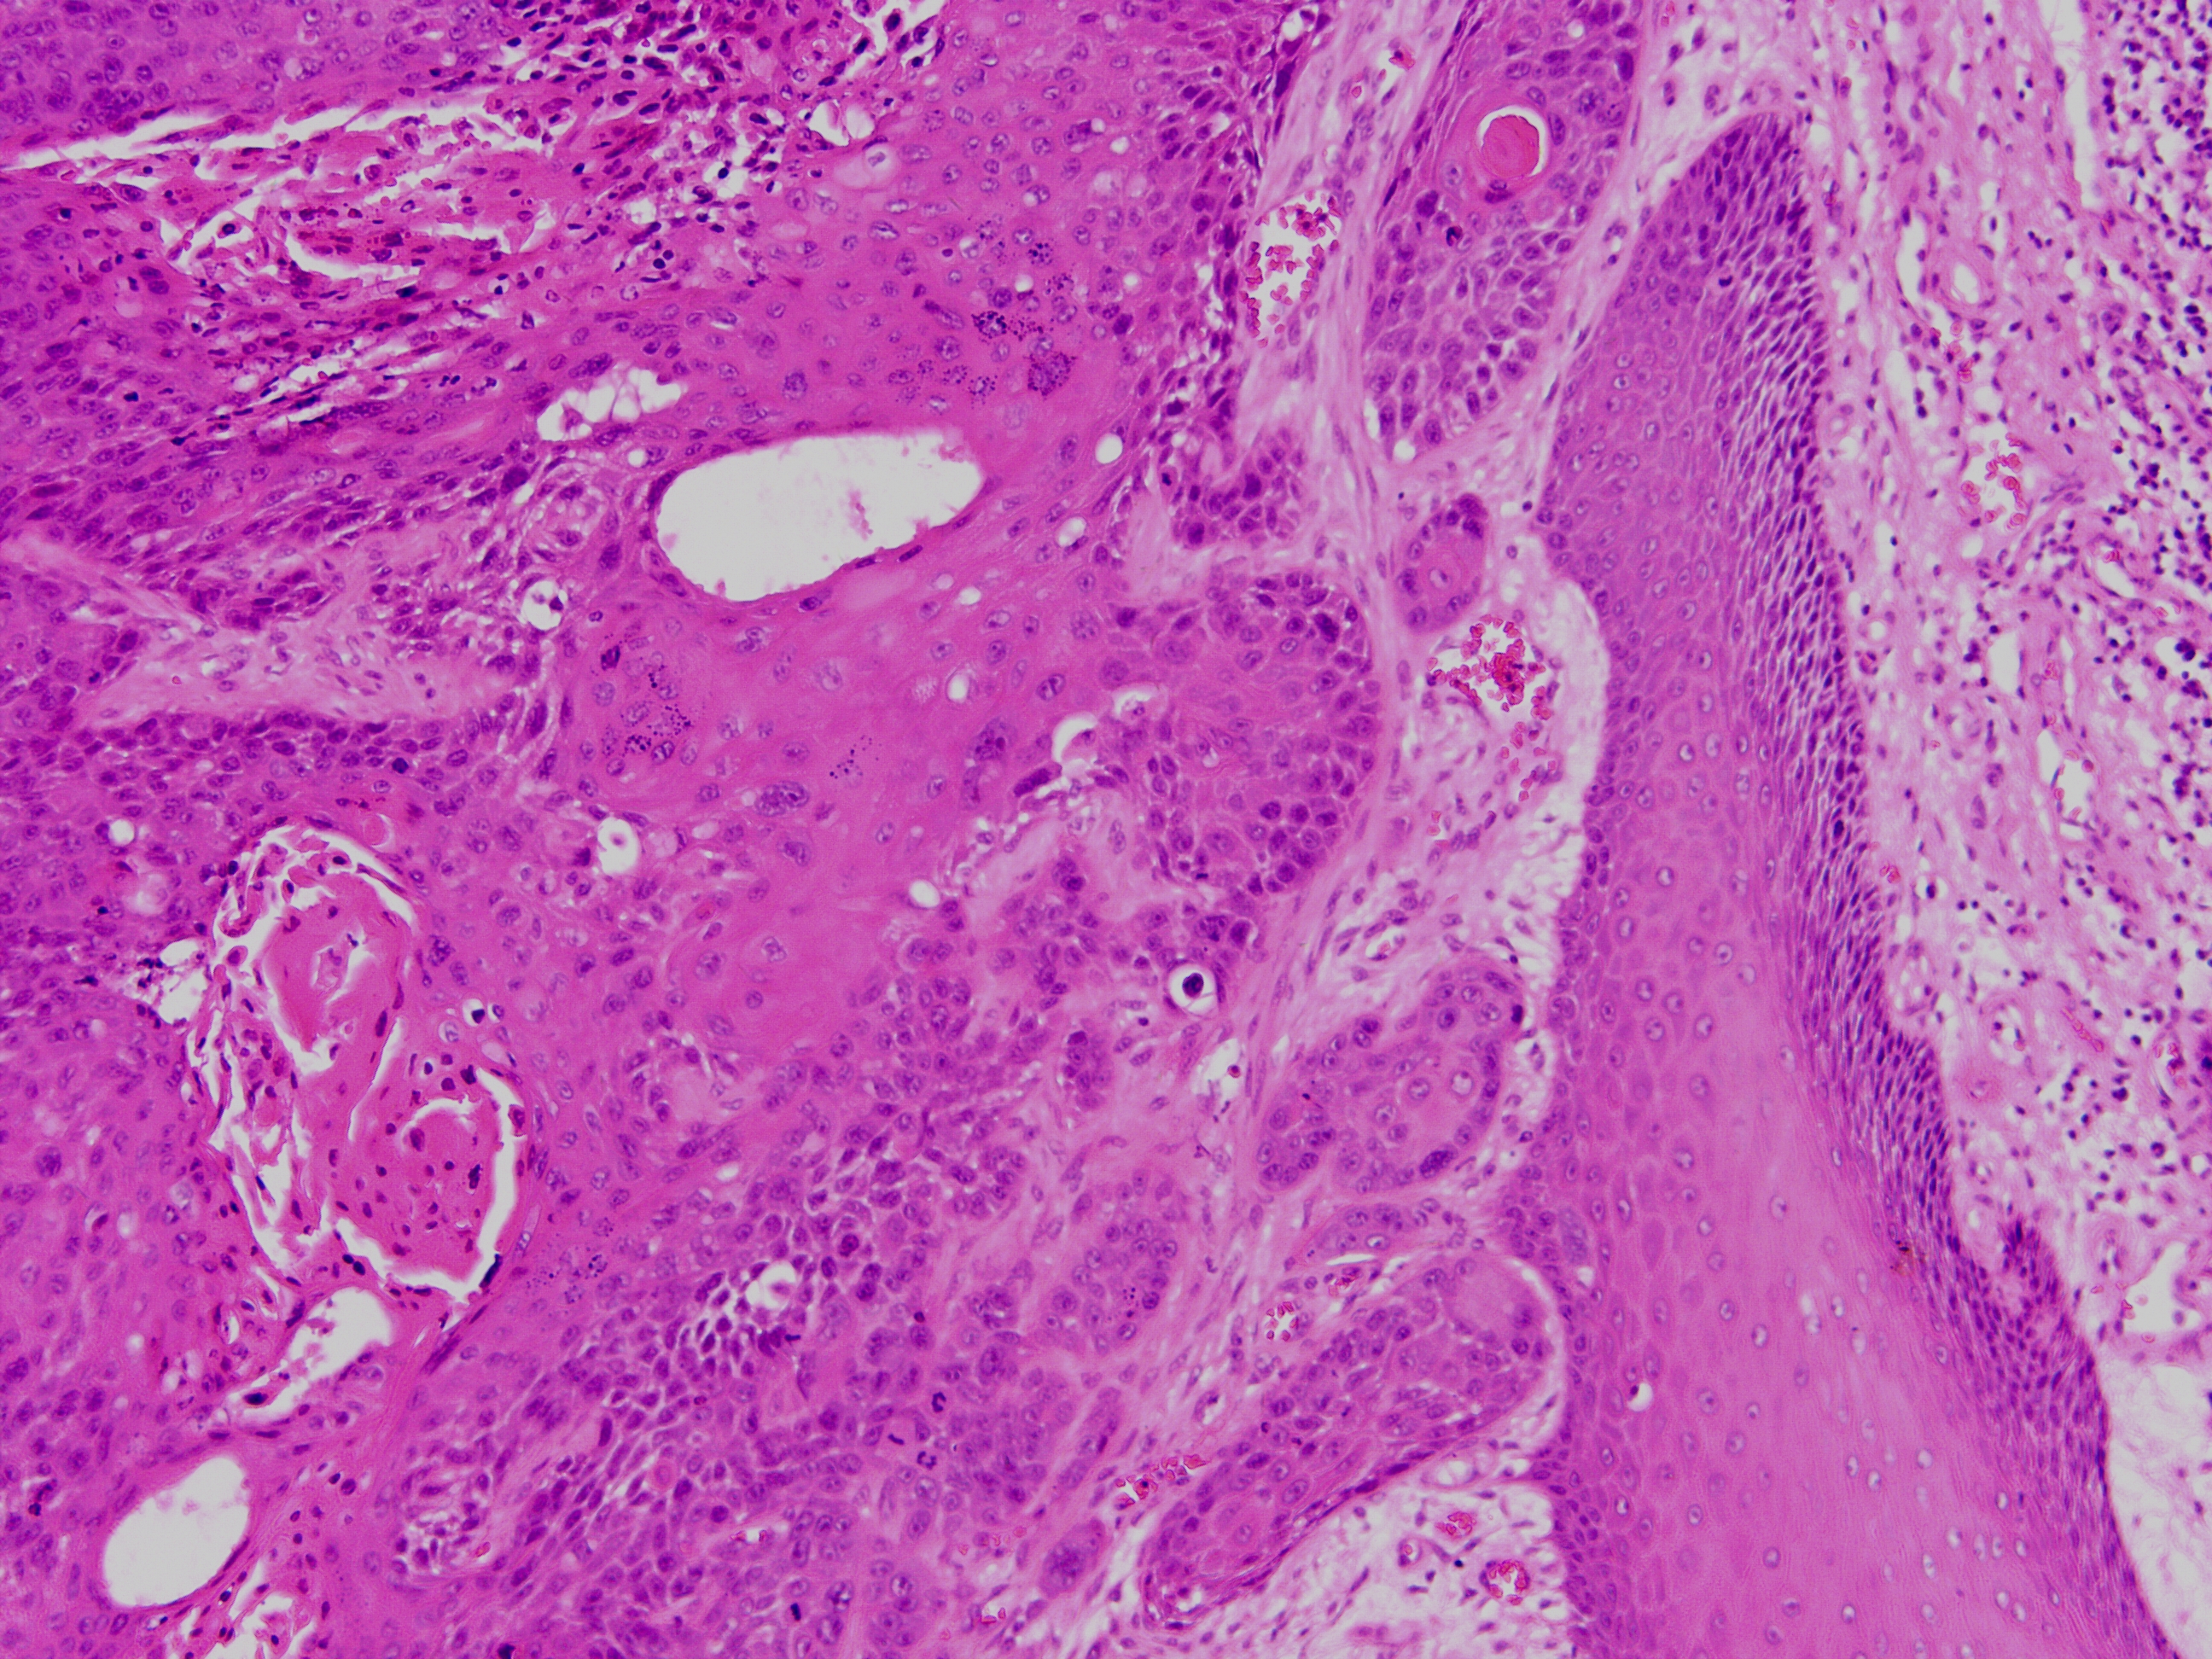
Figure 1. H&E, original magnification x100.
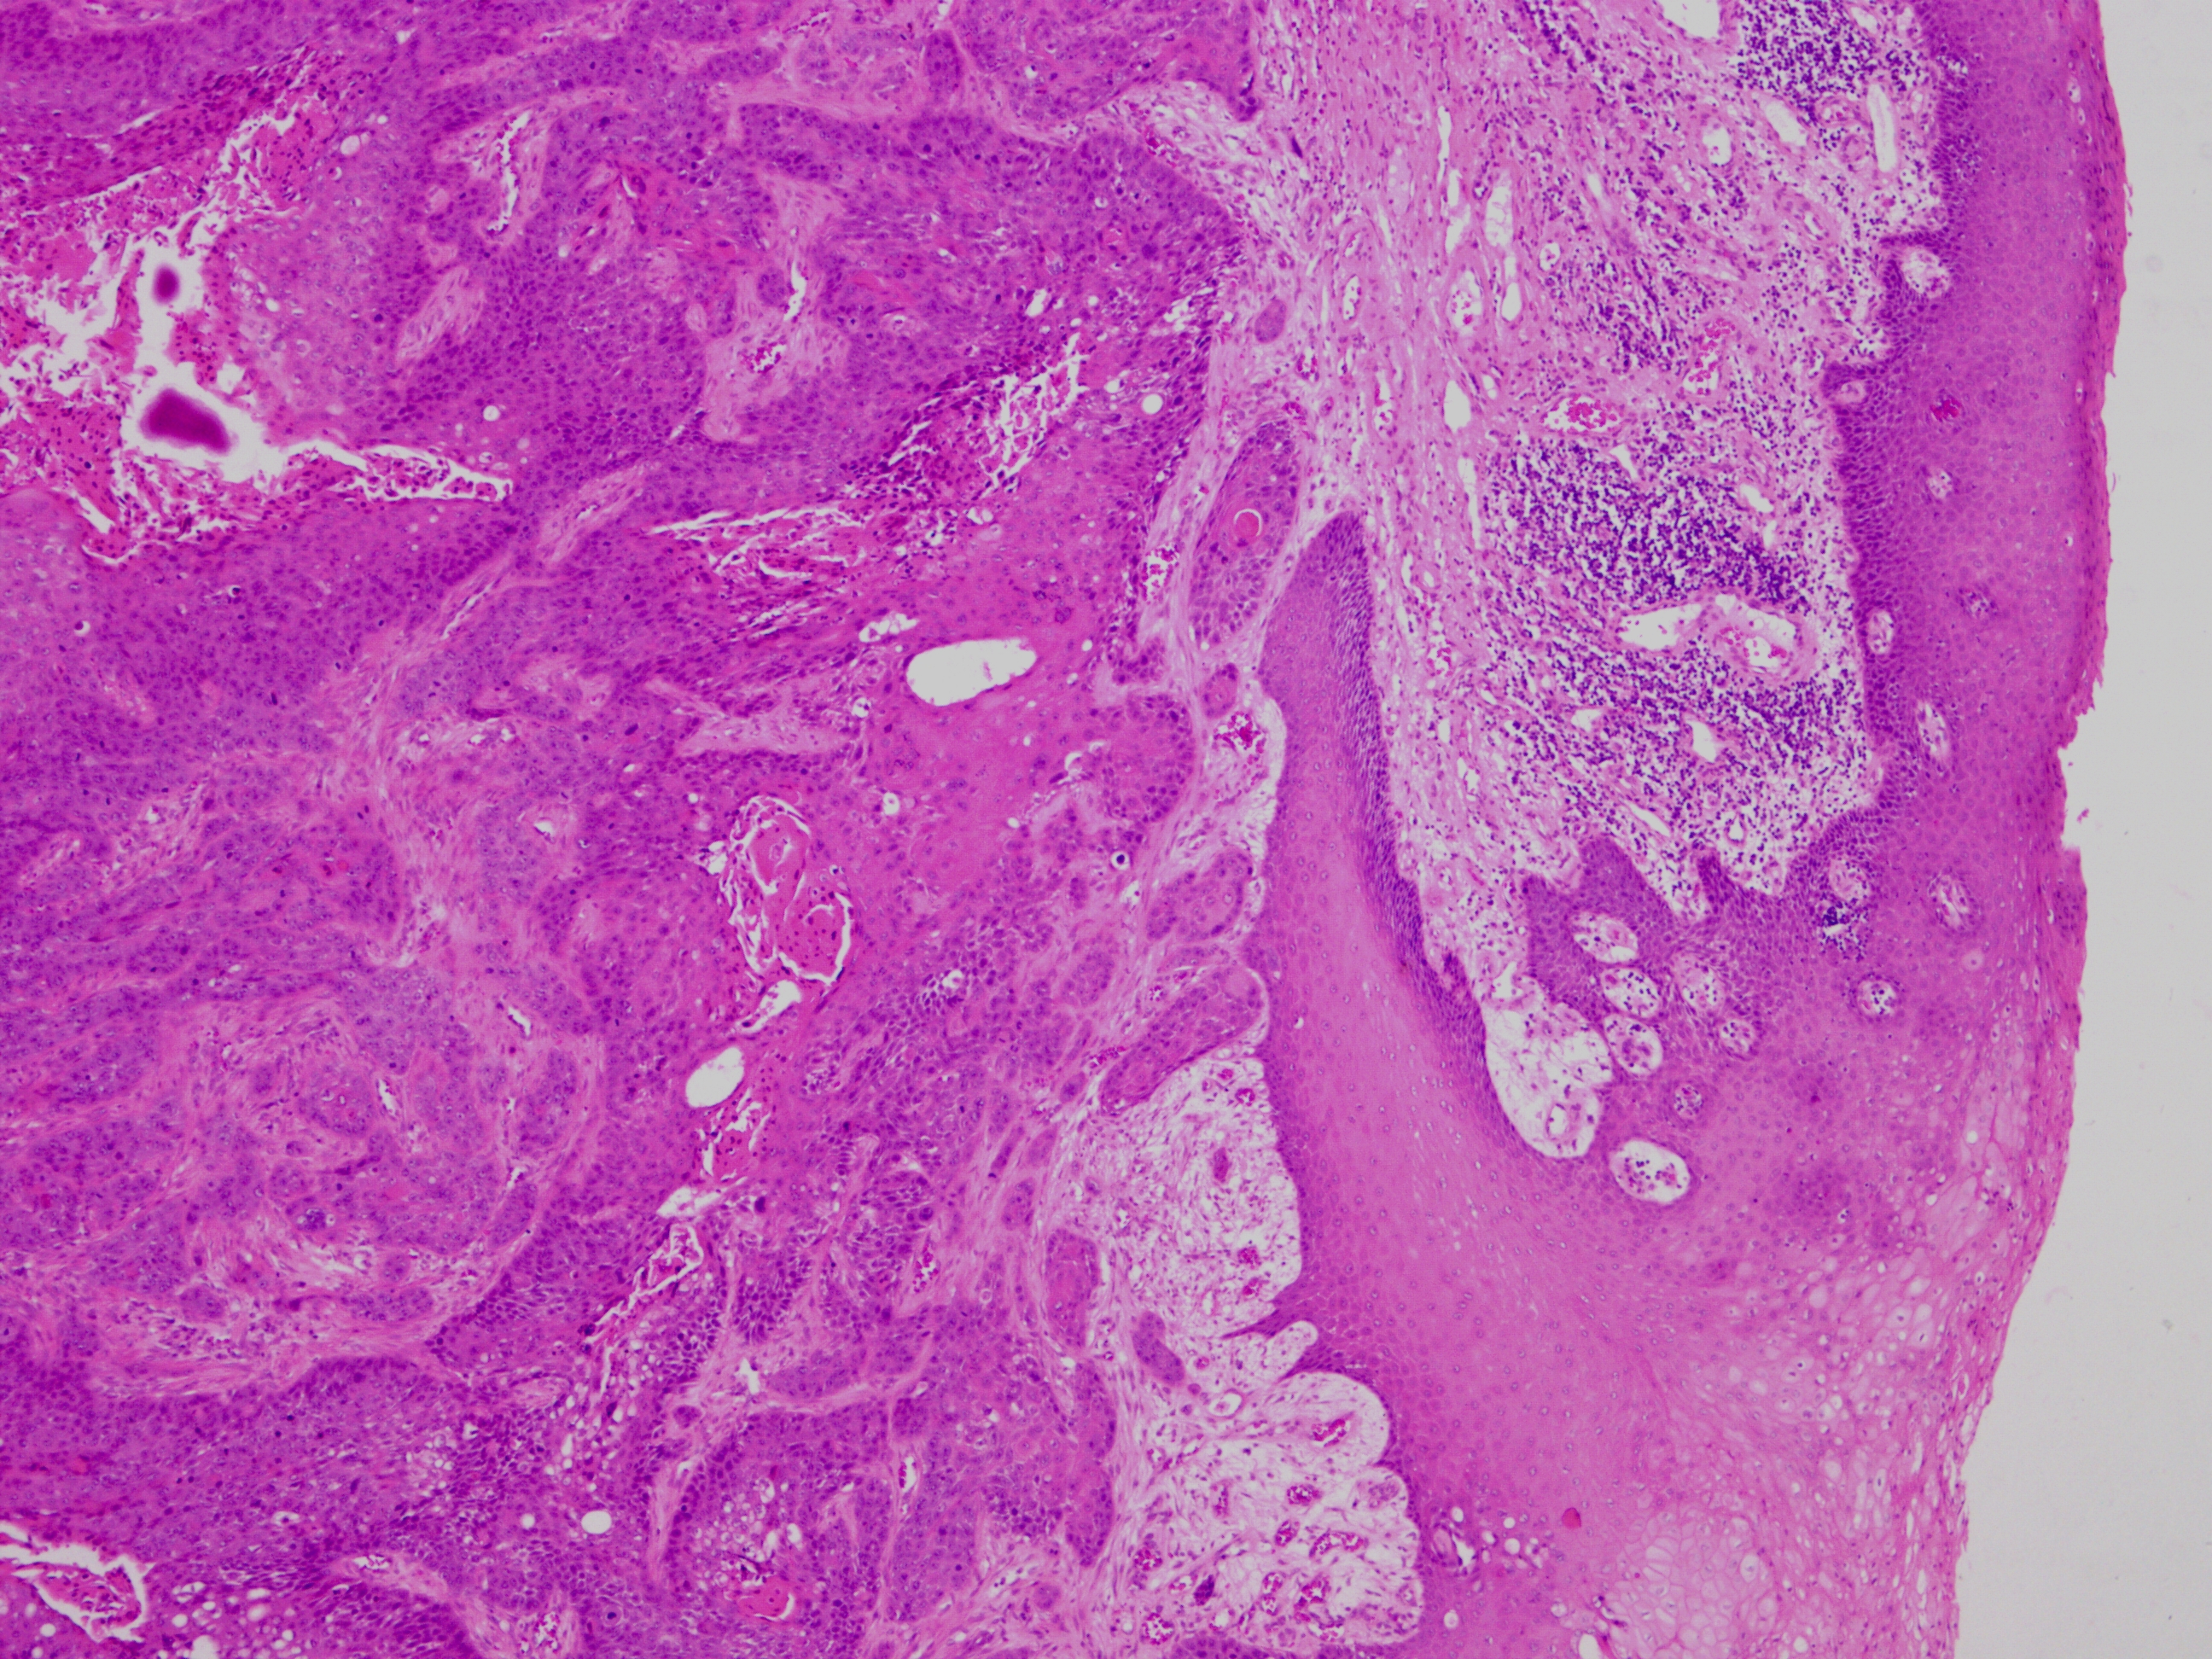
Figure 2. H&E, original magnification x40.
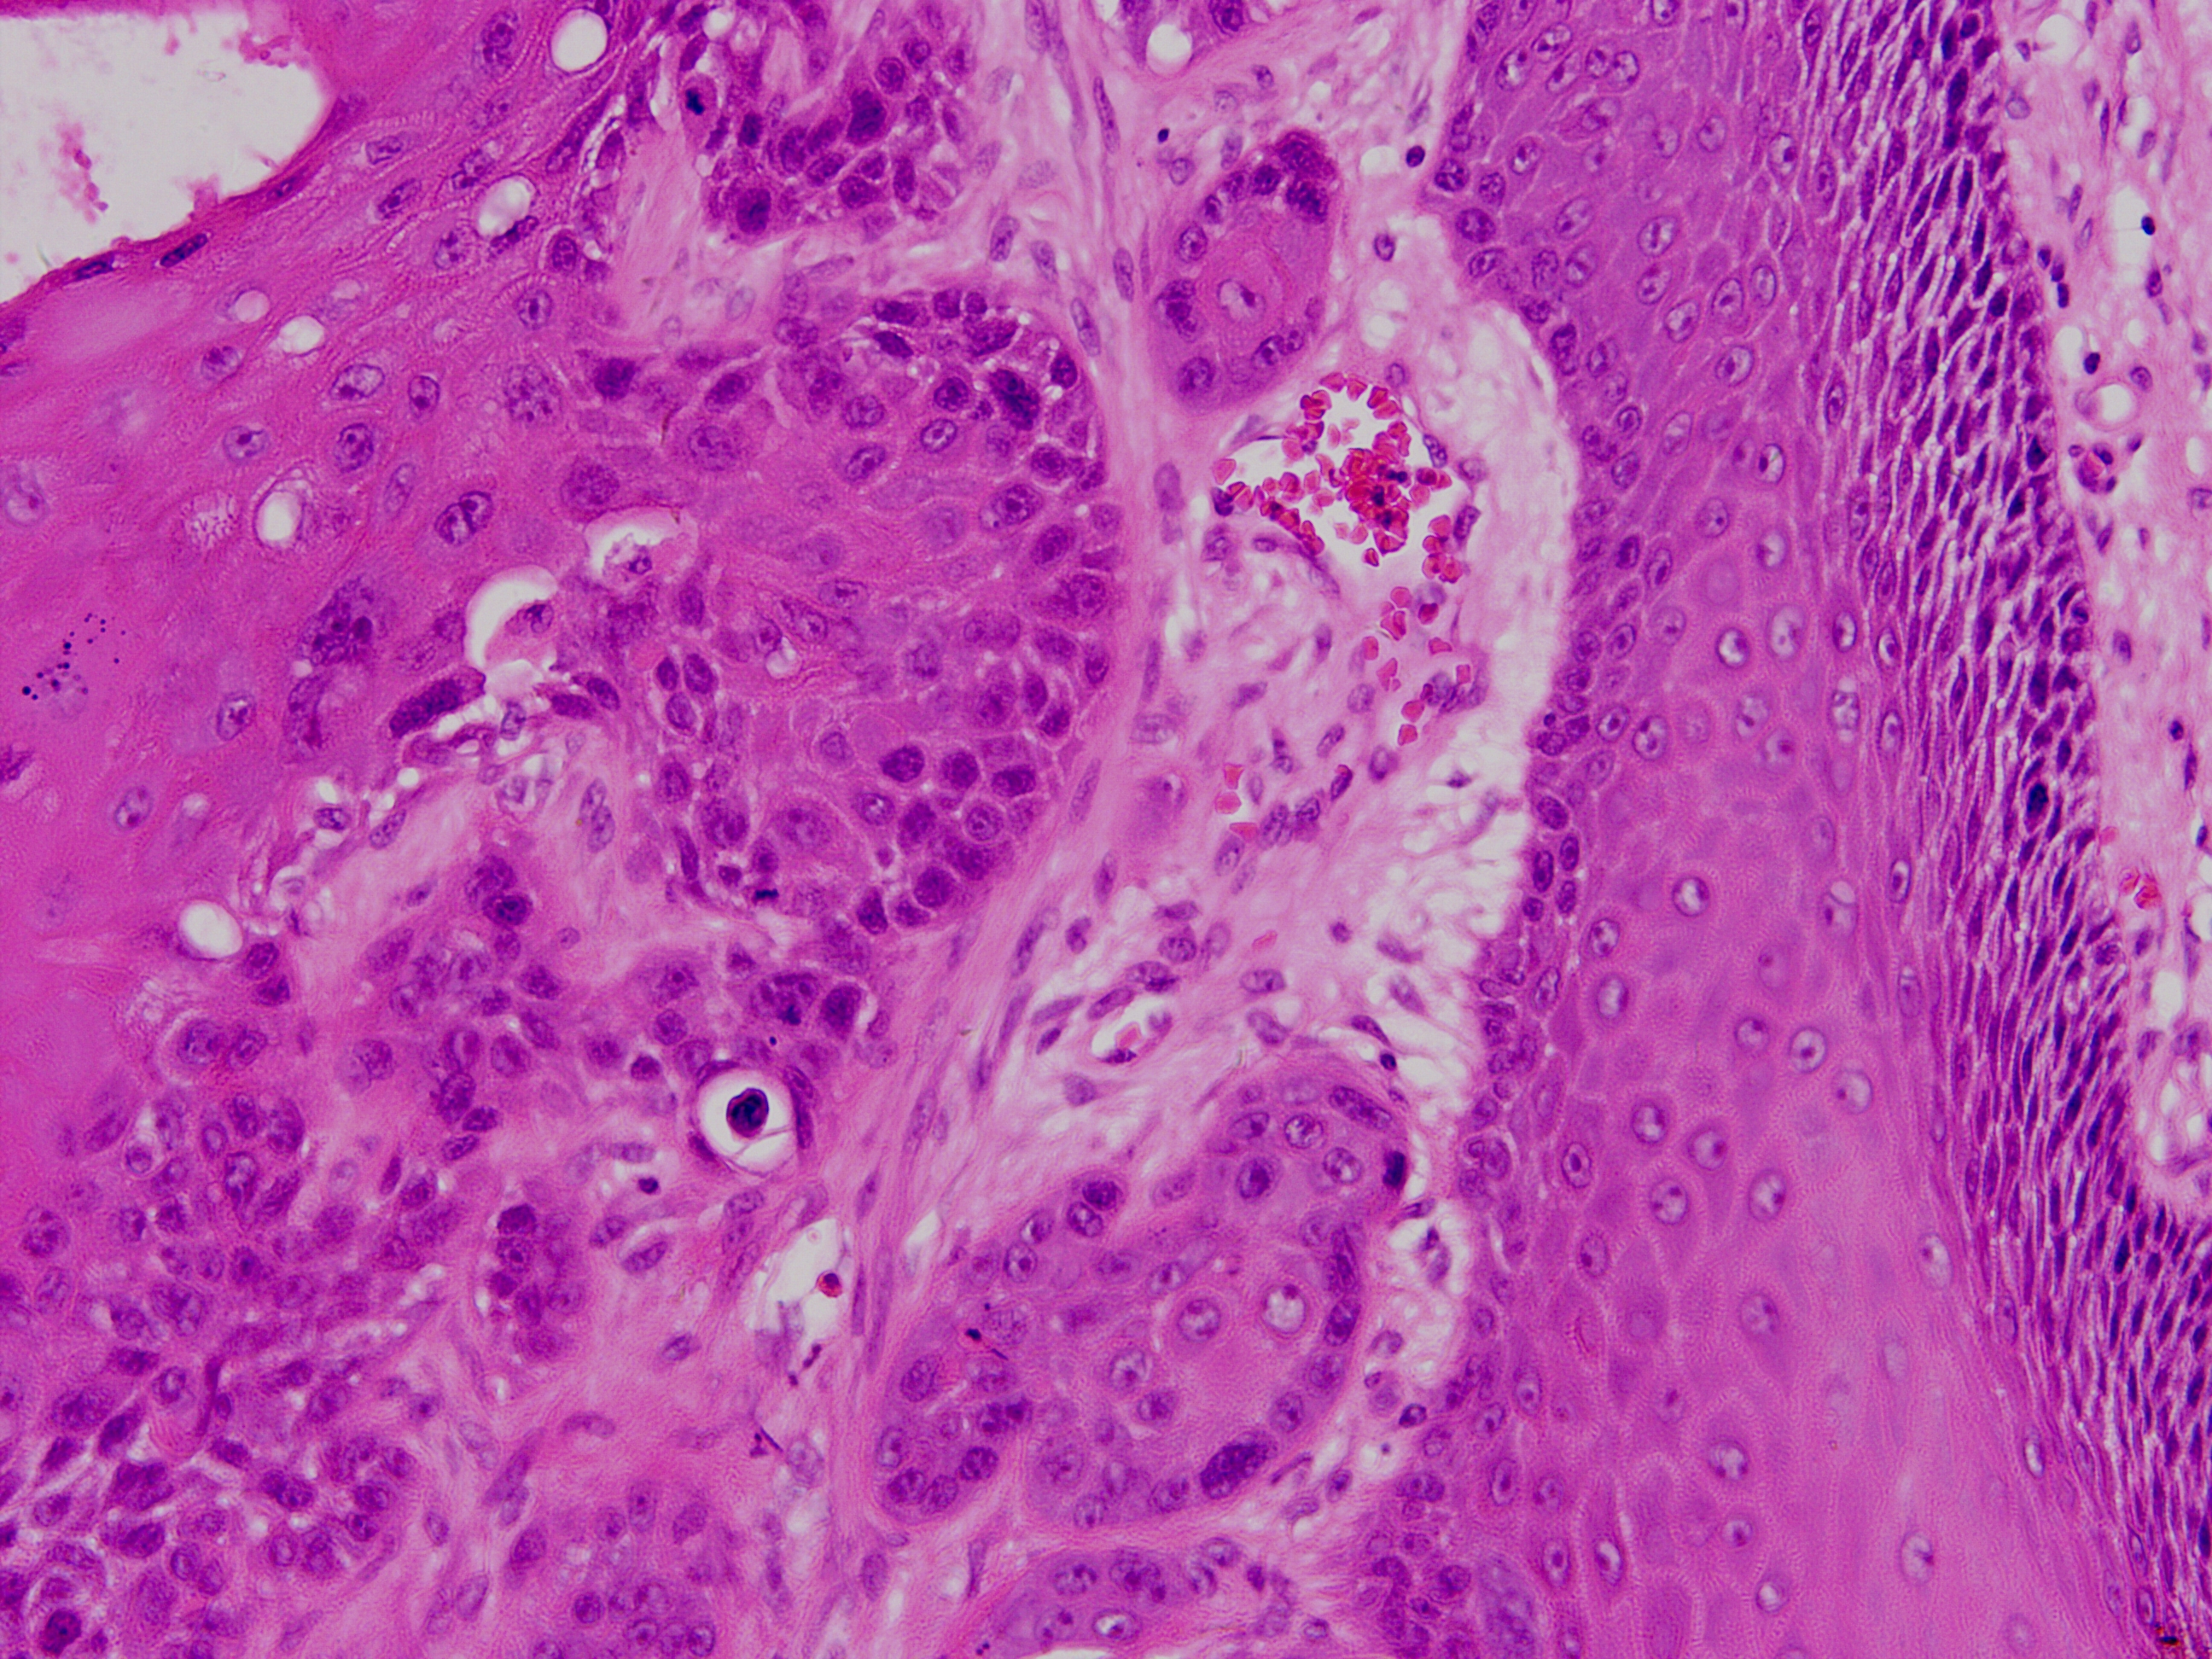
Figure 3. H&E, original magnification x200.
Three microscope photos: a lesion removed from the floor of the mouth, stained with H&E, showing the tumor.
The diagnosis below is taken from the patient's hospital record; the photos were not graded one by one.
The patient's tumor was reported as squamous cell carcinoma, moderately differentiated.